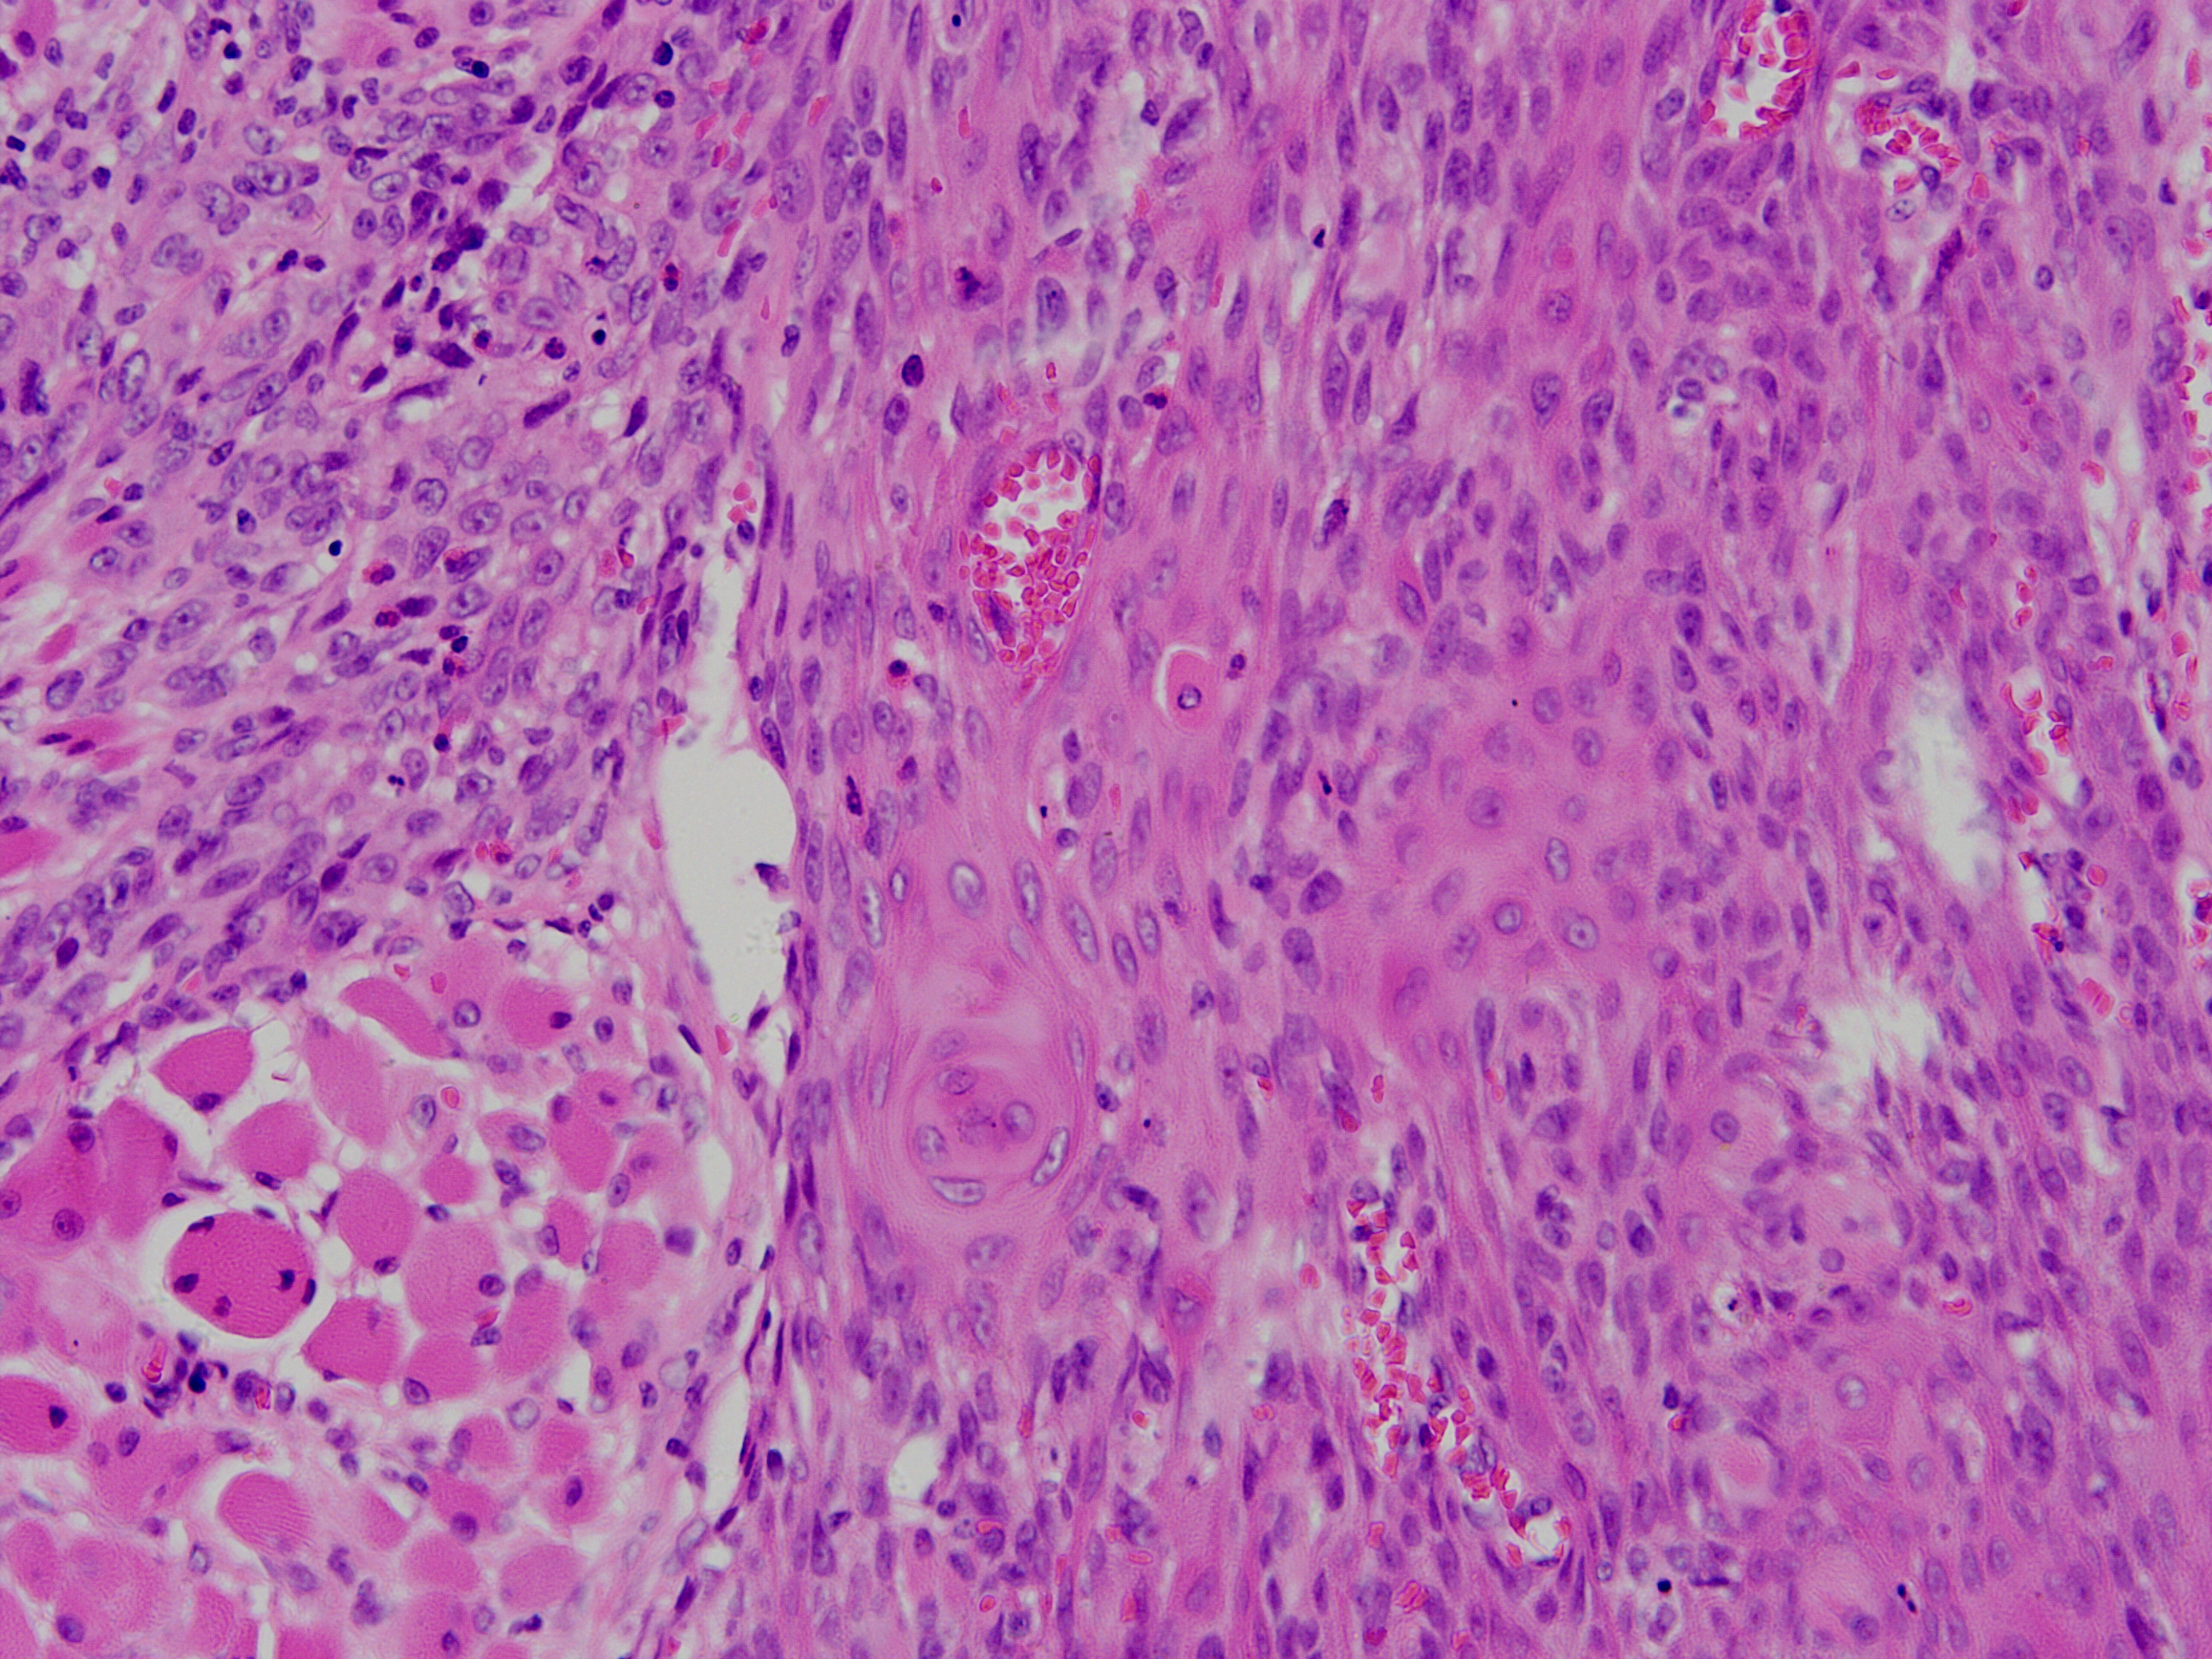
Figure 1. H&E, original magnification x200.
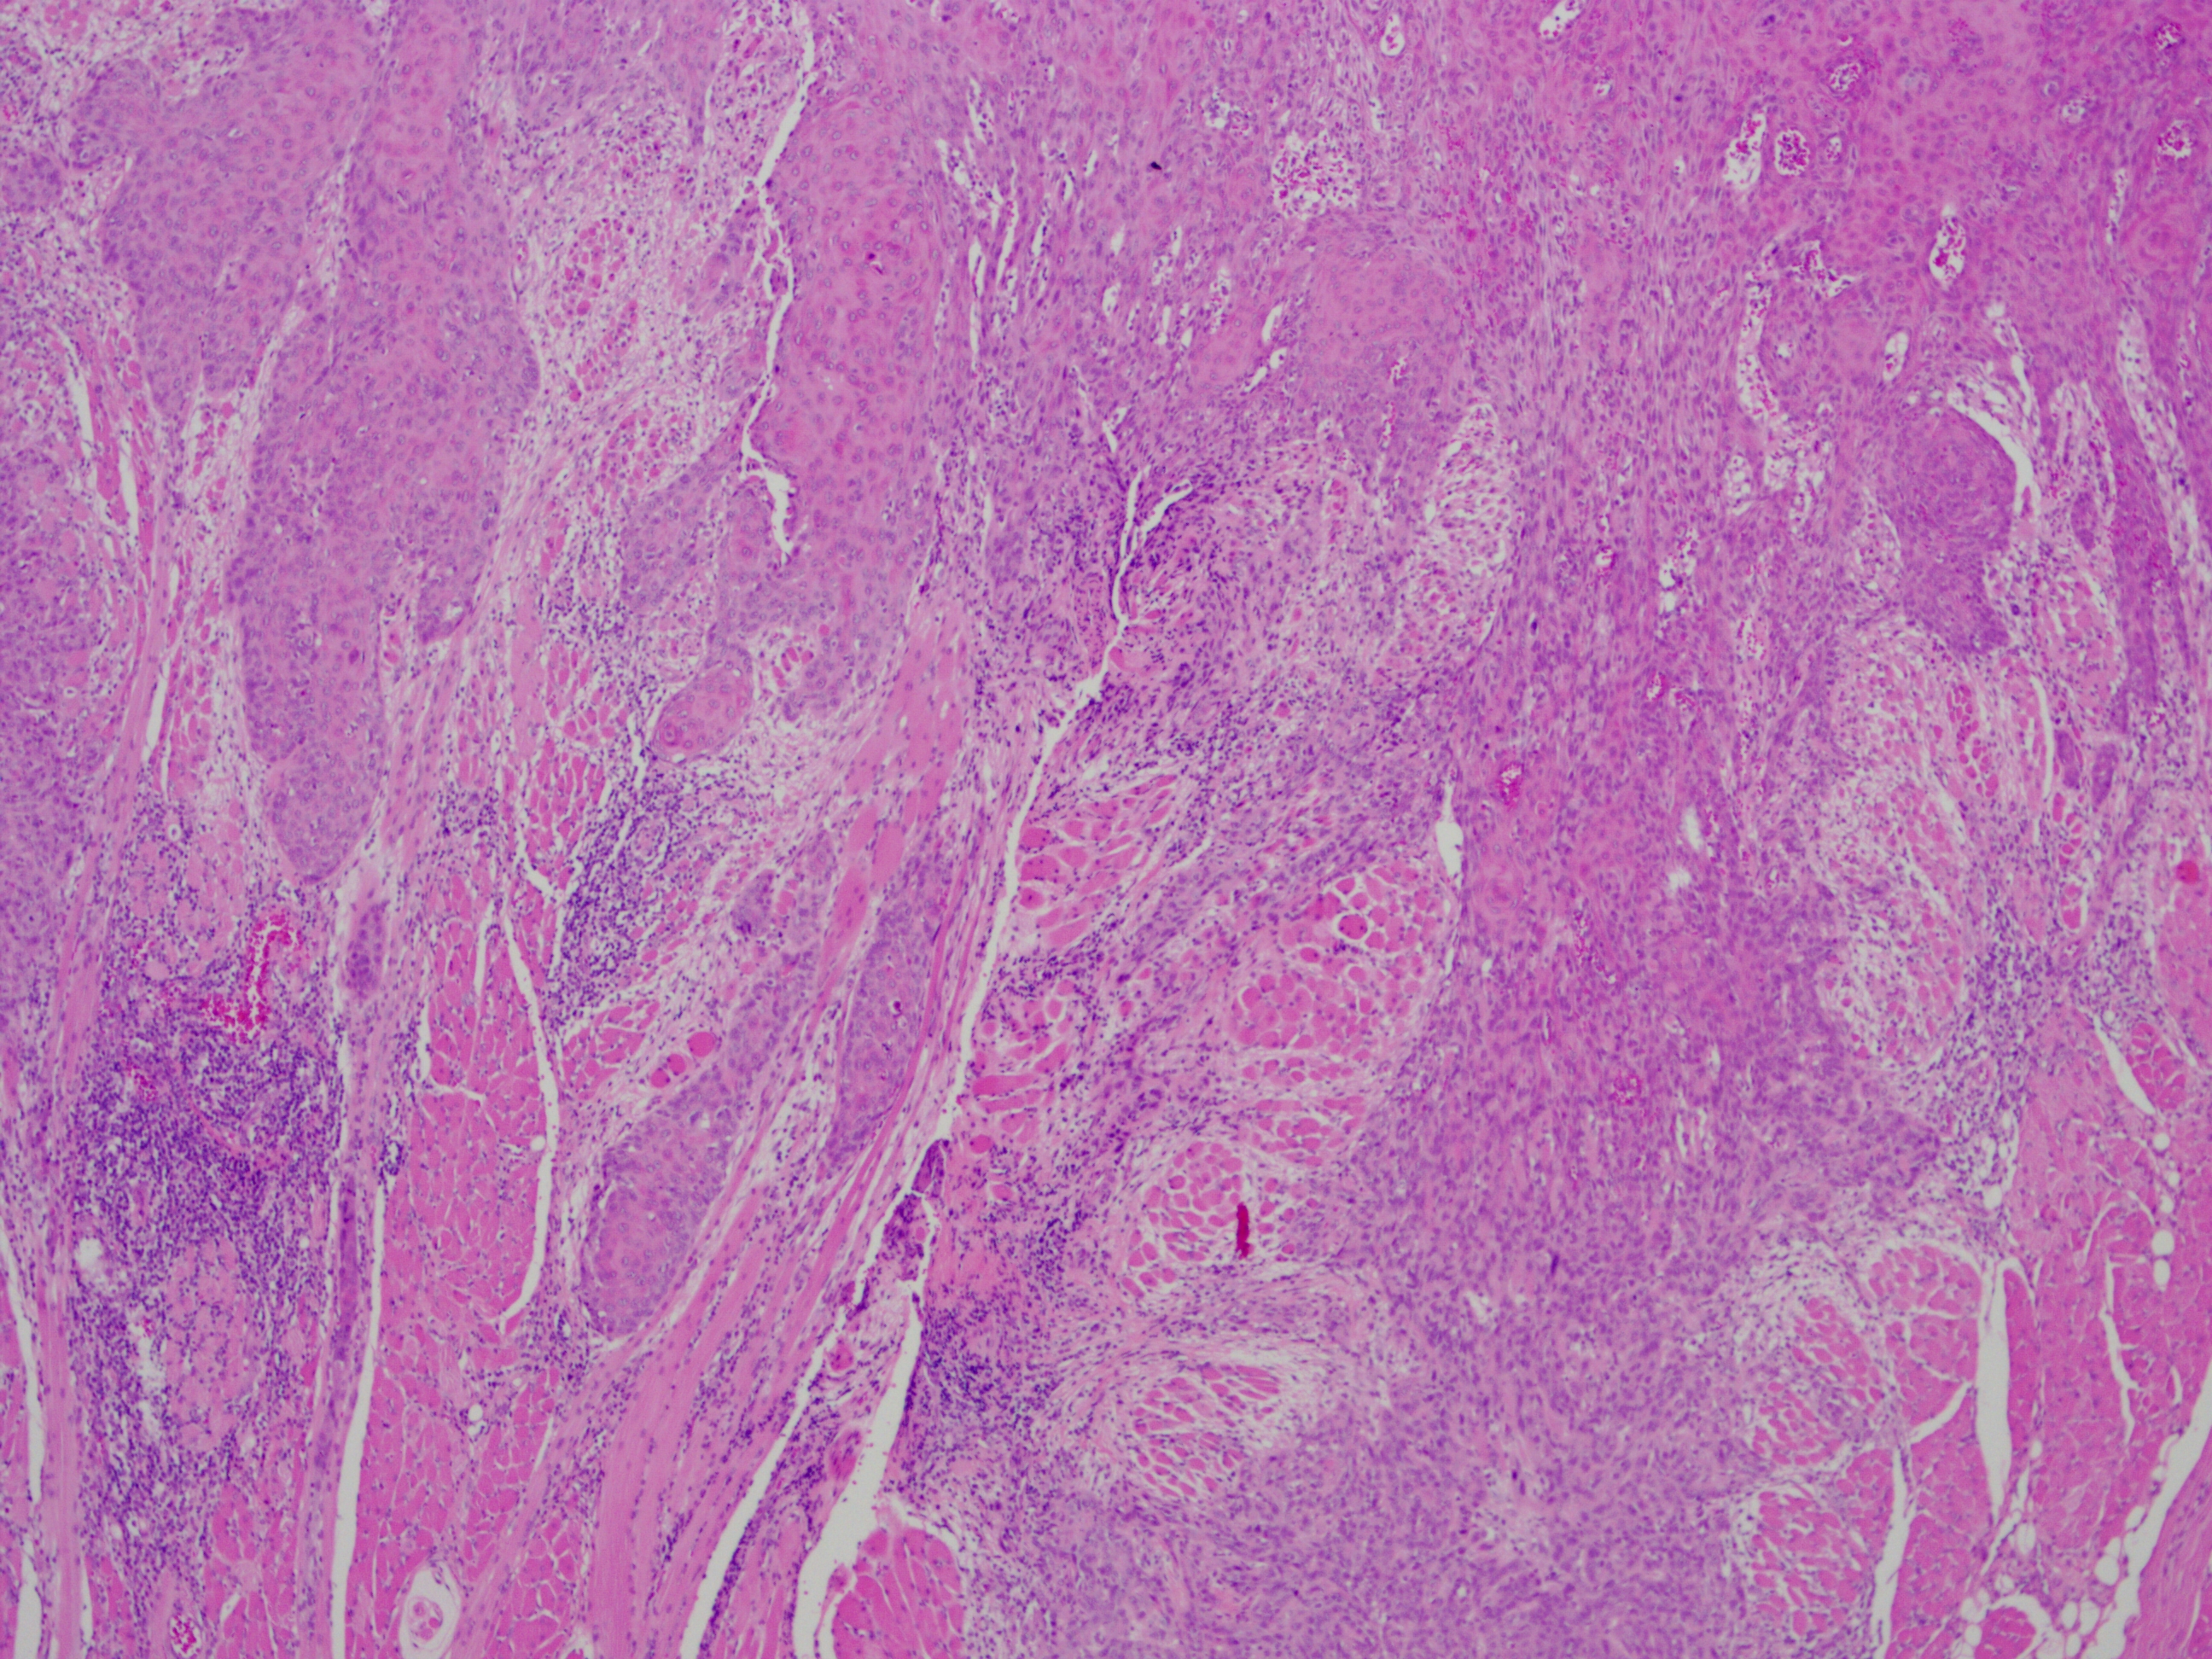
Figure 2. H&E, original magnification x40.
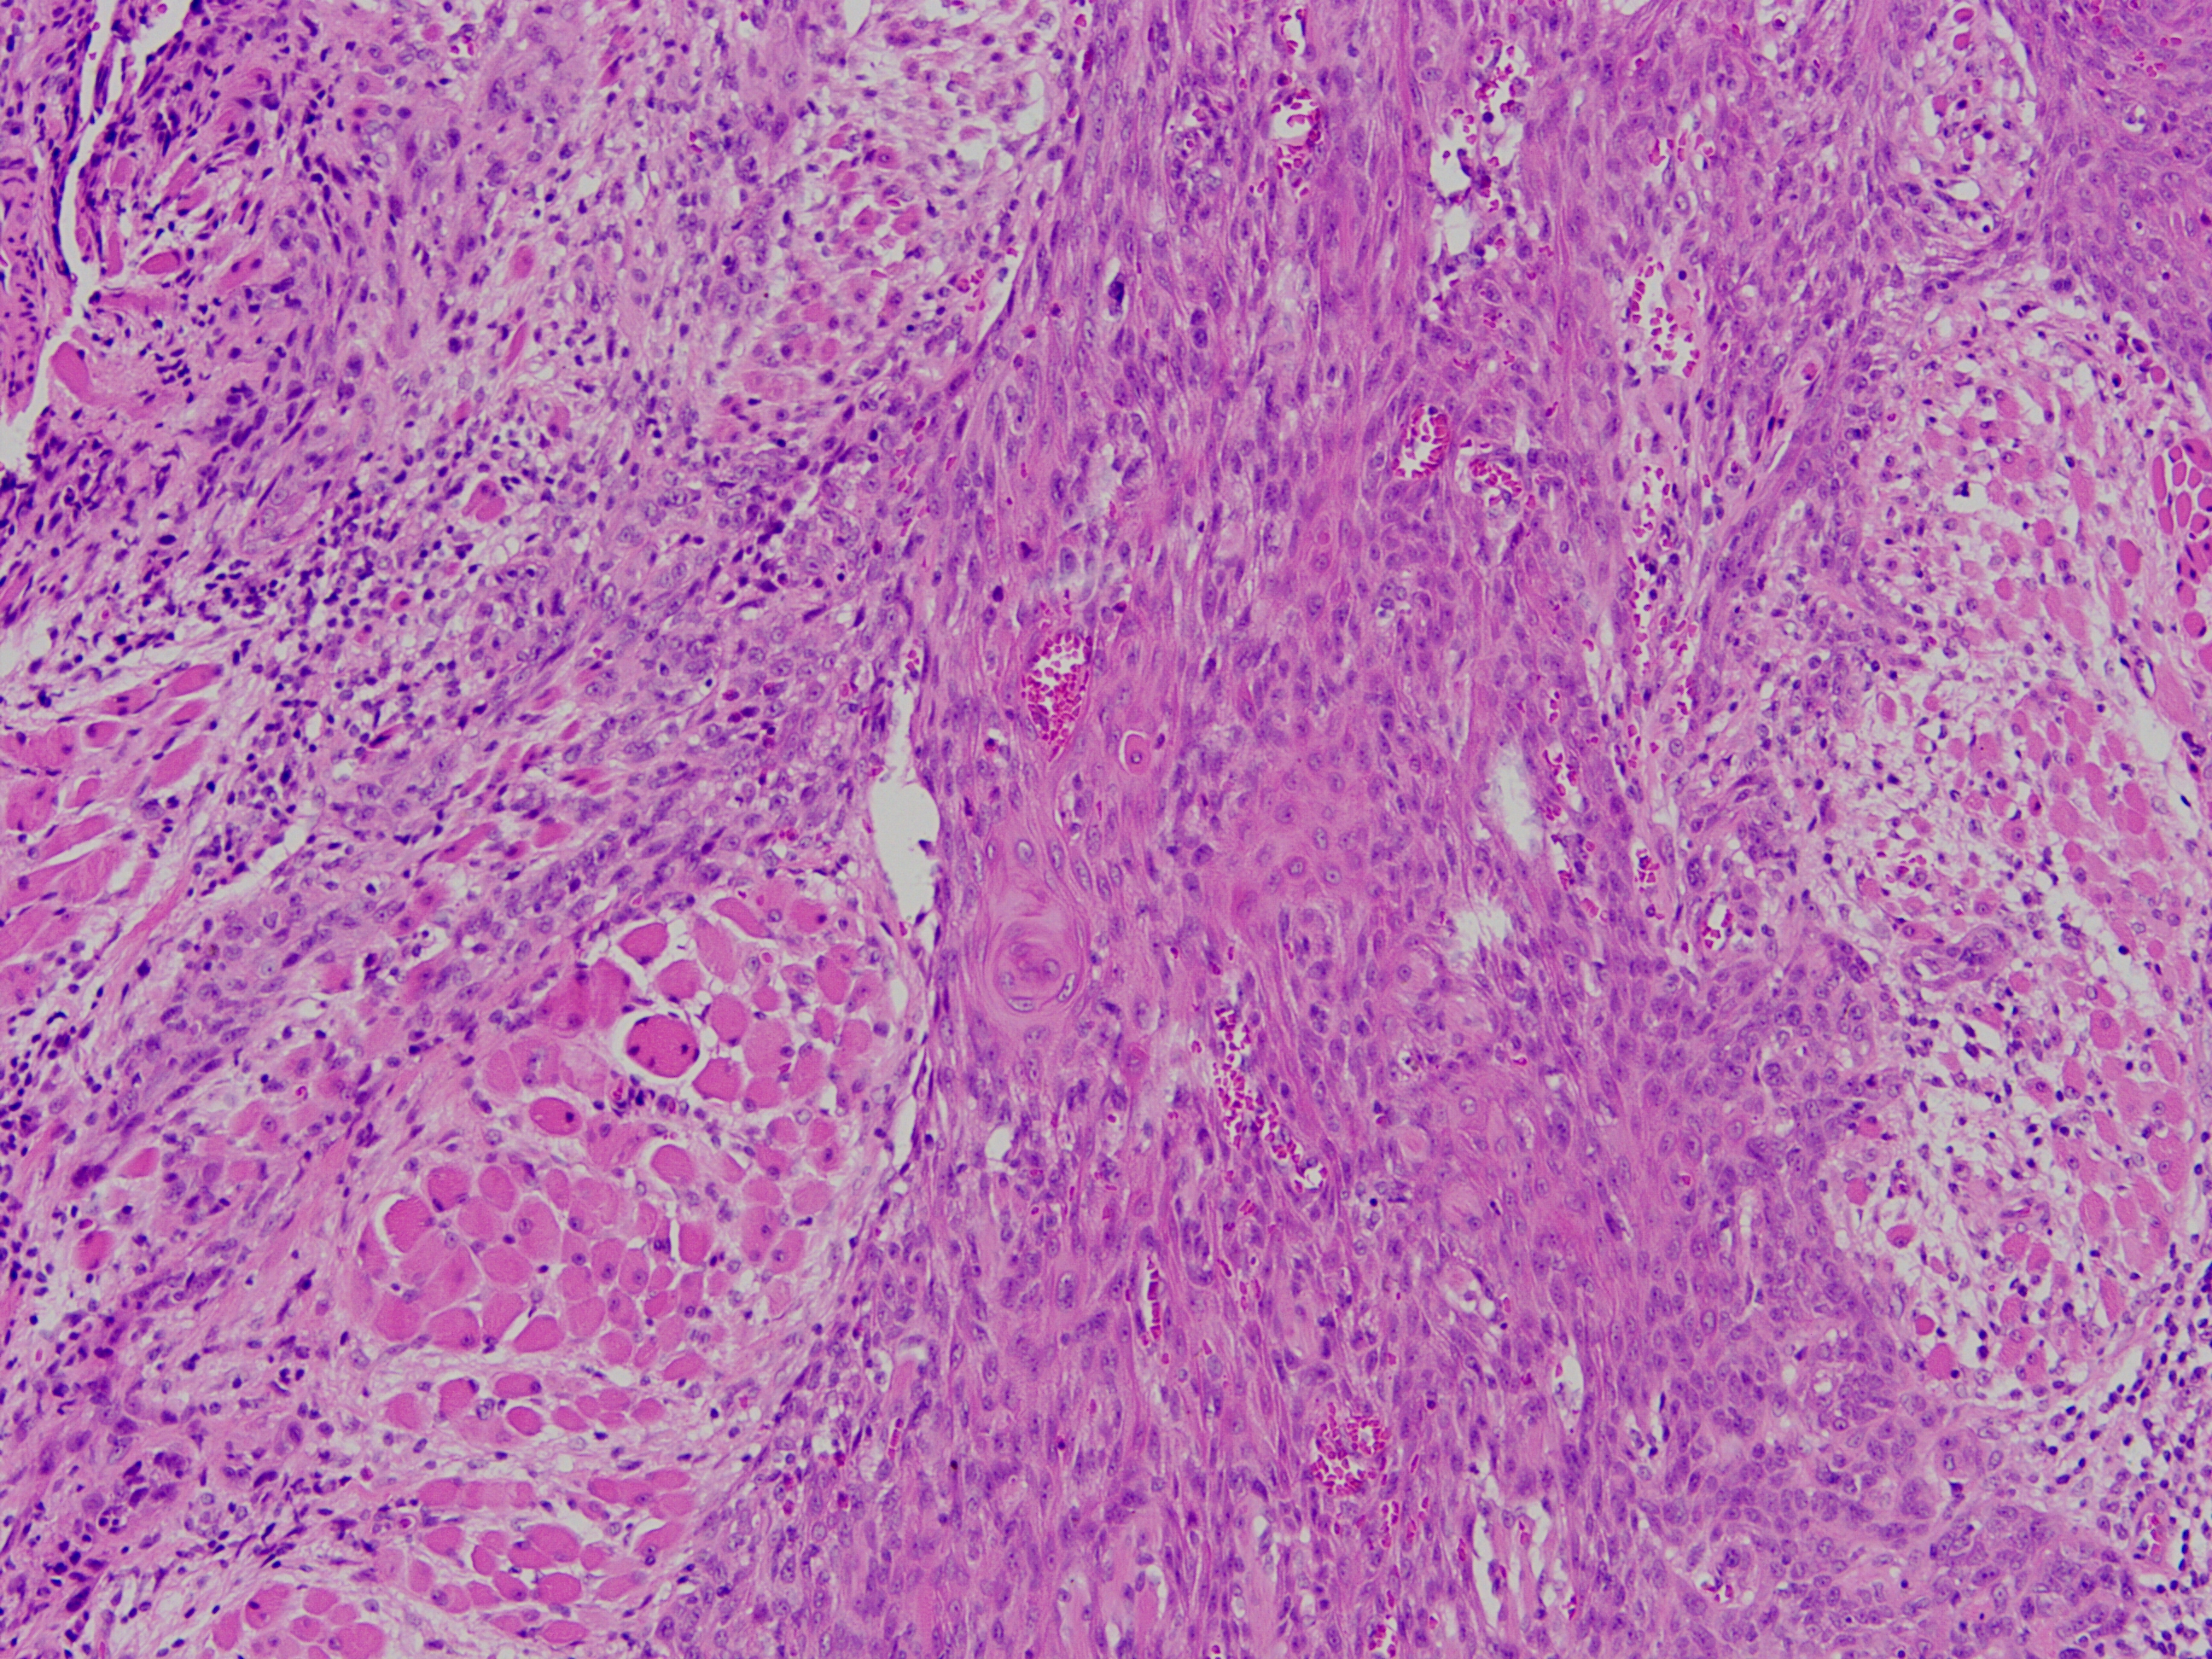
Figure 3. H&E, original magnification x100.
Formalin-fixed, paraffin-embedded tissue from the tongue, stained with H&E; three microscope photos from the core of the tumor.
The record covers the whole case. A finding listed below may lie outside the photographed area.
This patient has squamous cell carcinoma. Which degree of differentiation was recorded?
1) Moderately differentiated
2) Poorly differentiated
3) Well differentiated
Answer: 1) Moderately differentiated.
There is no record of perineural invasion, vascular invasion or metastasis to head and neck lymph nodes. The record gives the surgical margin as clear of tumor.